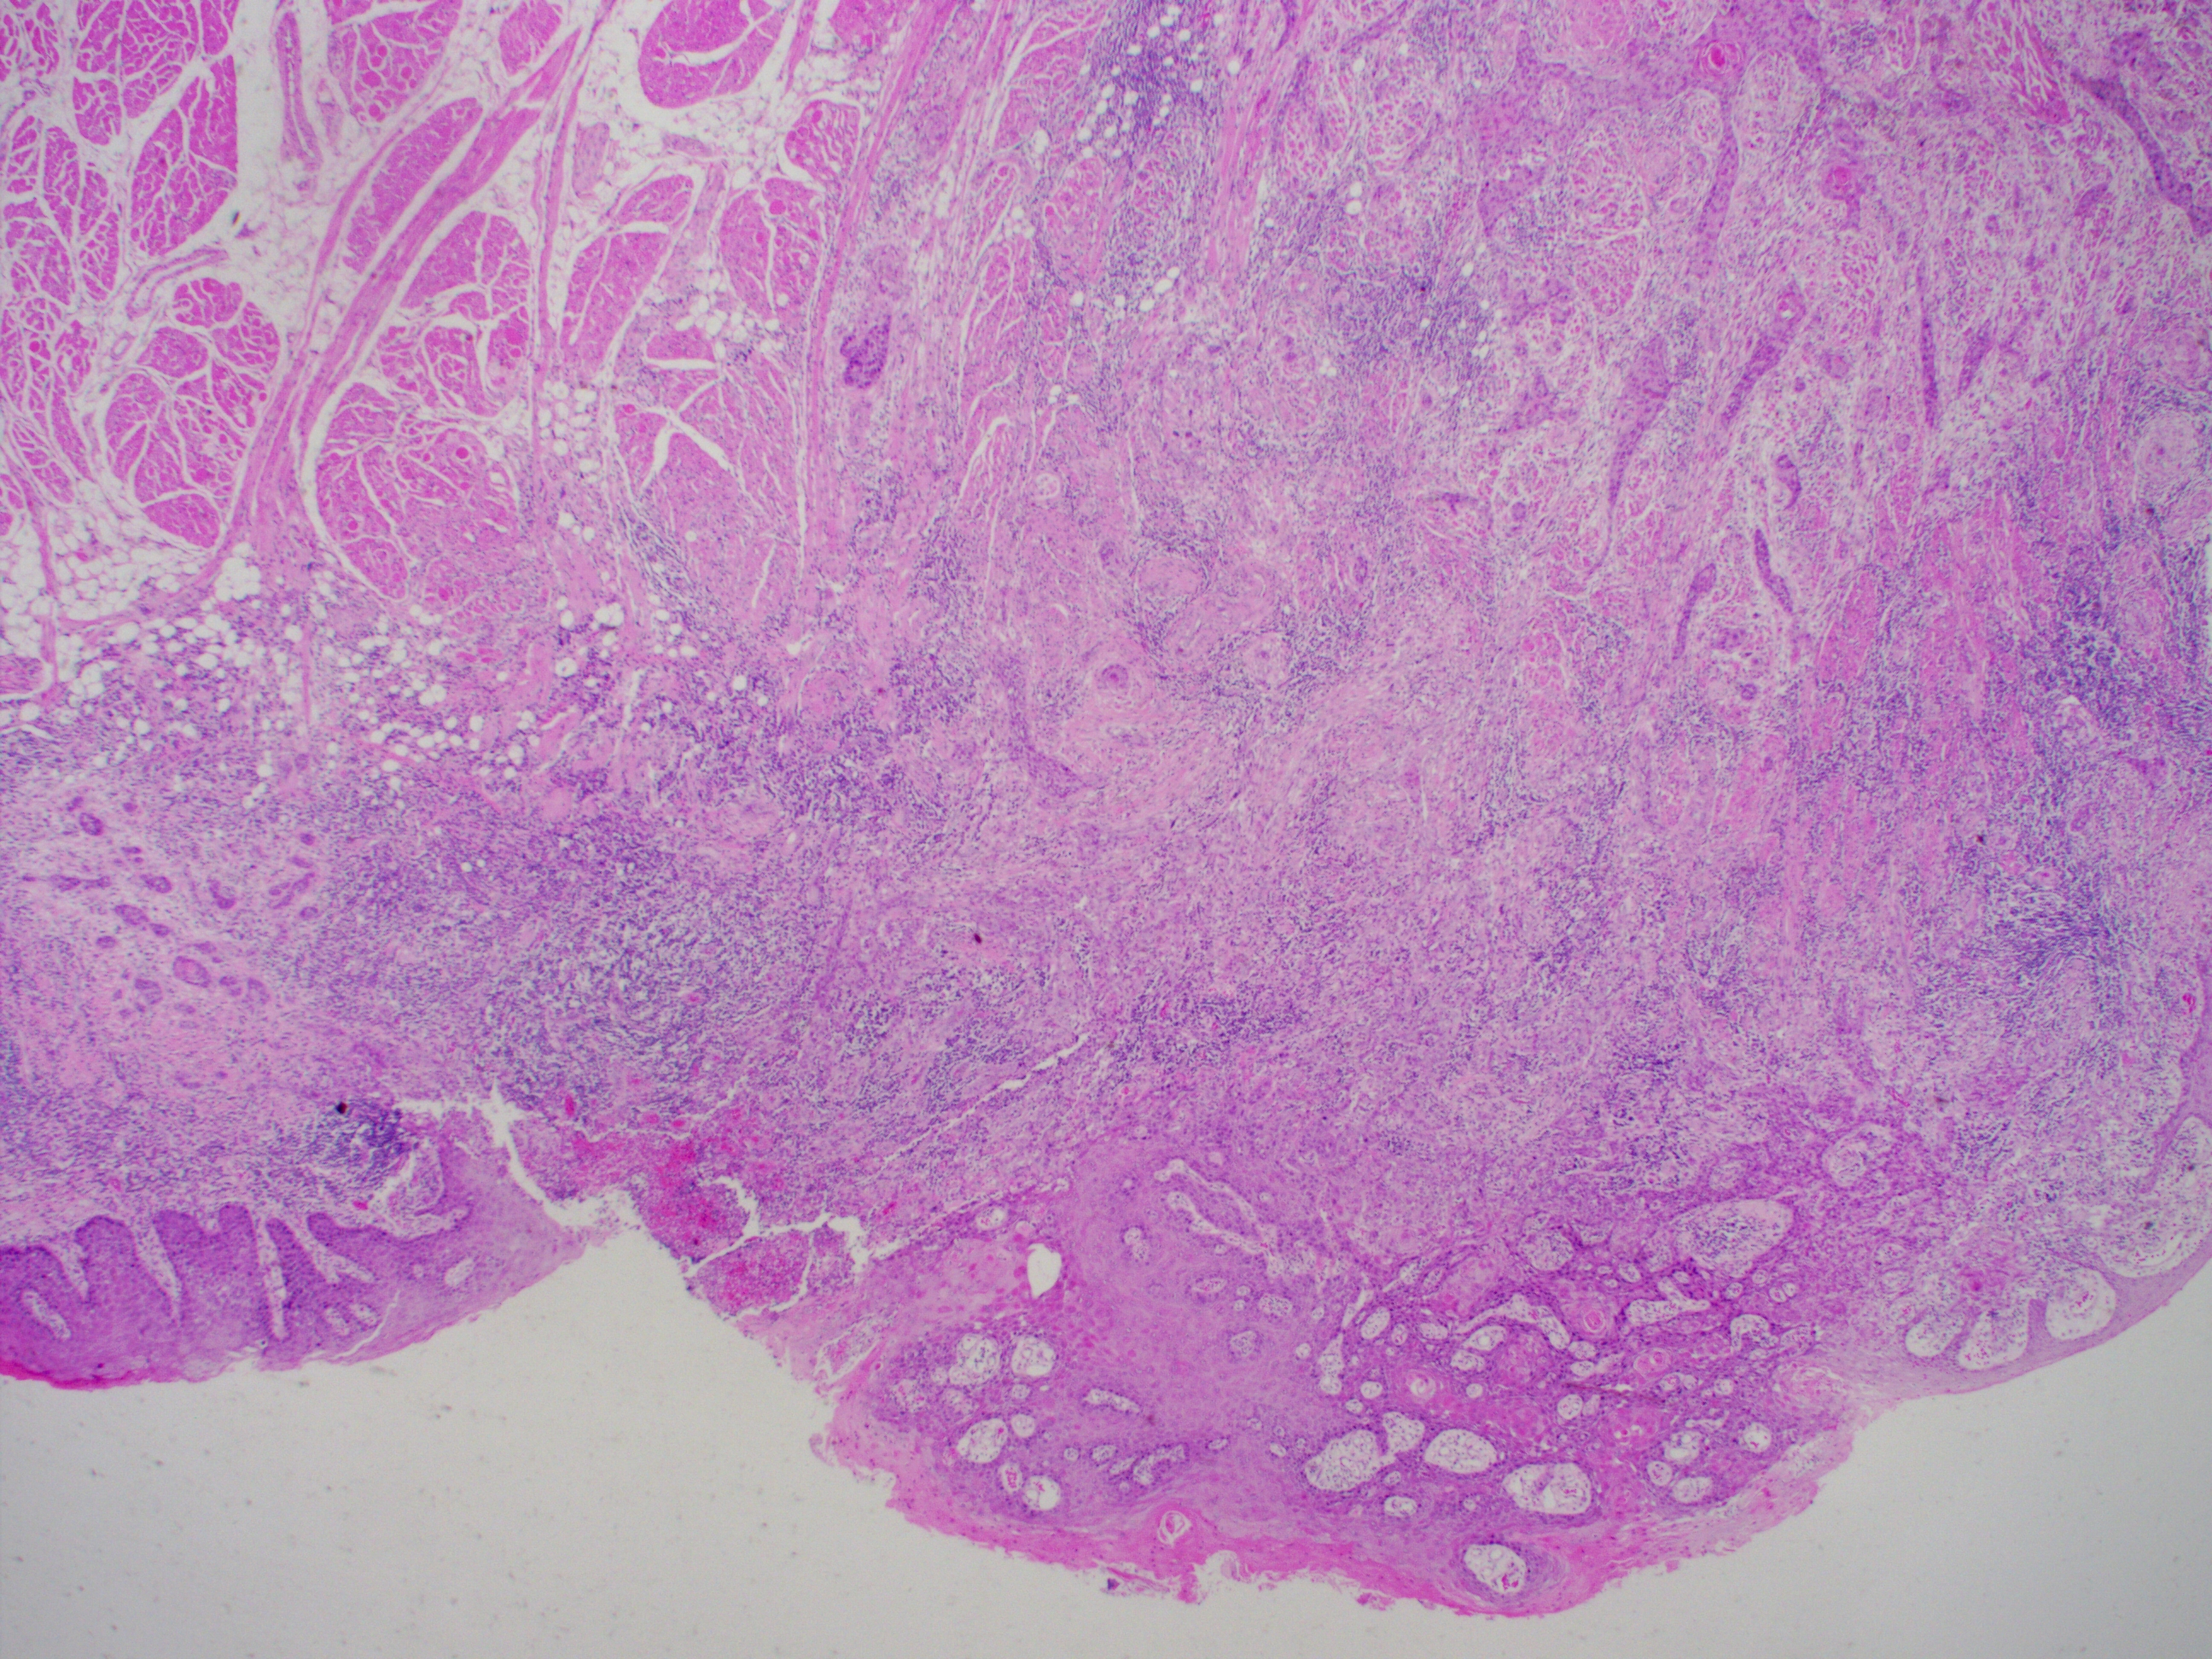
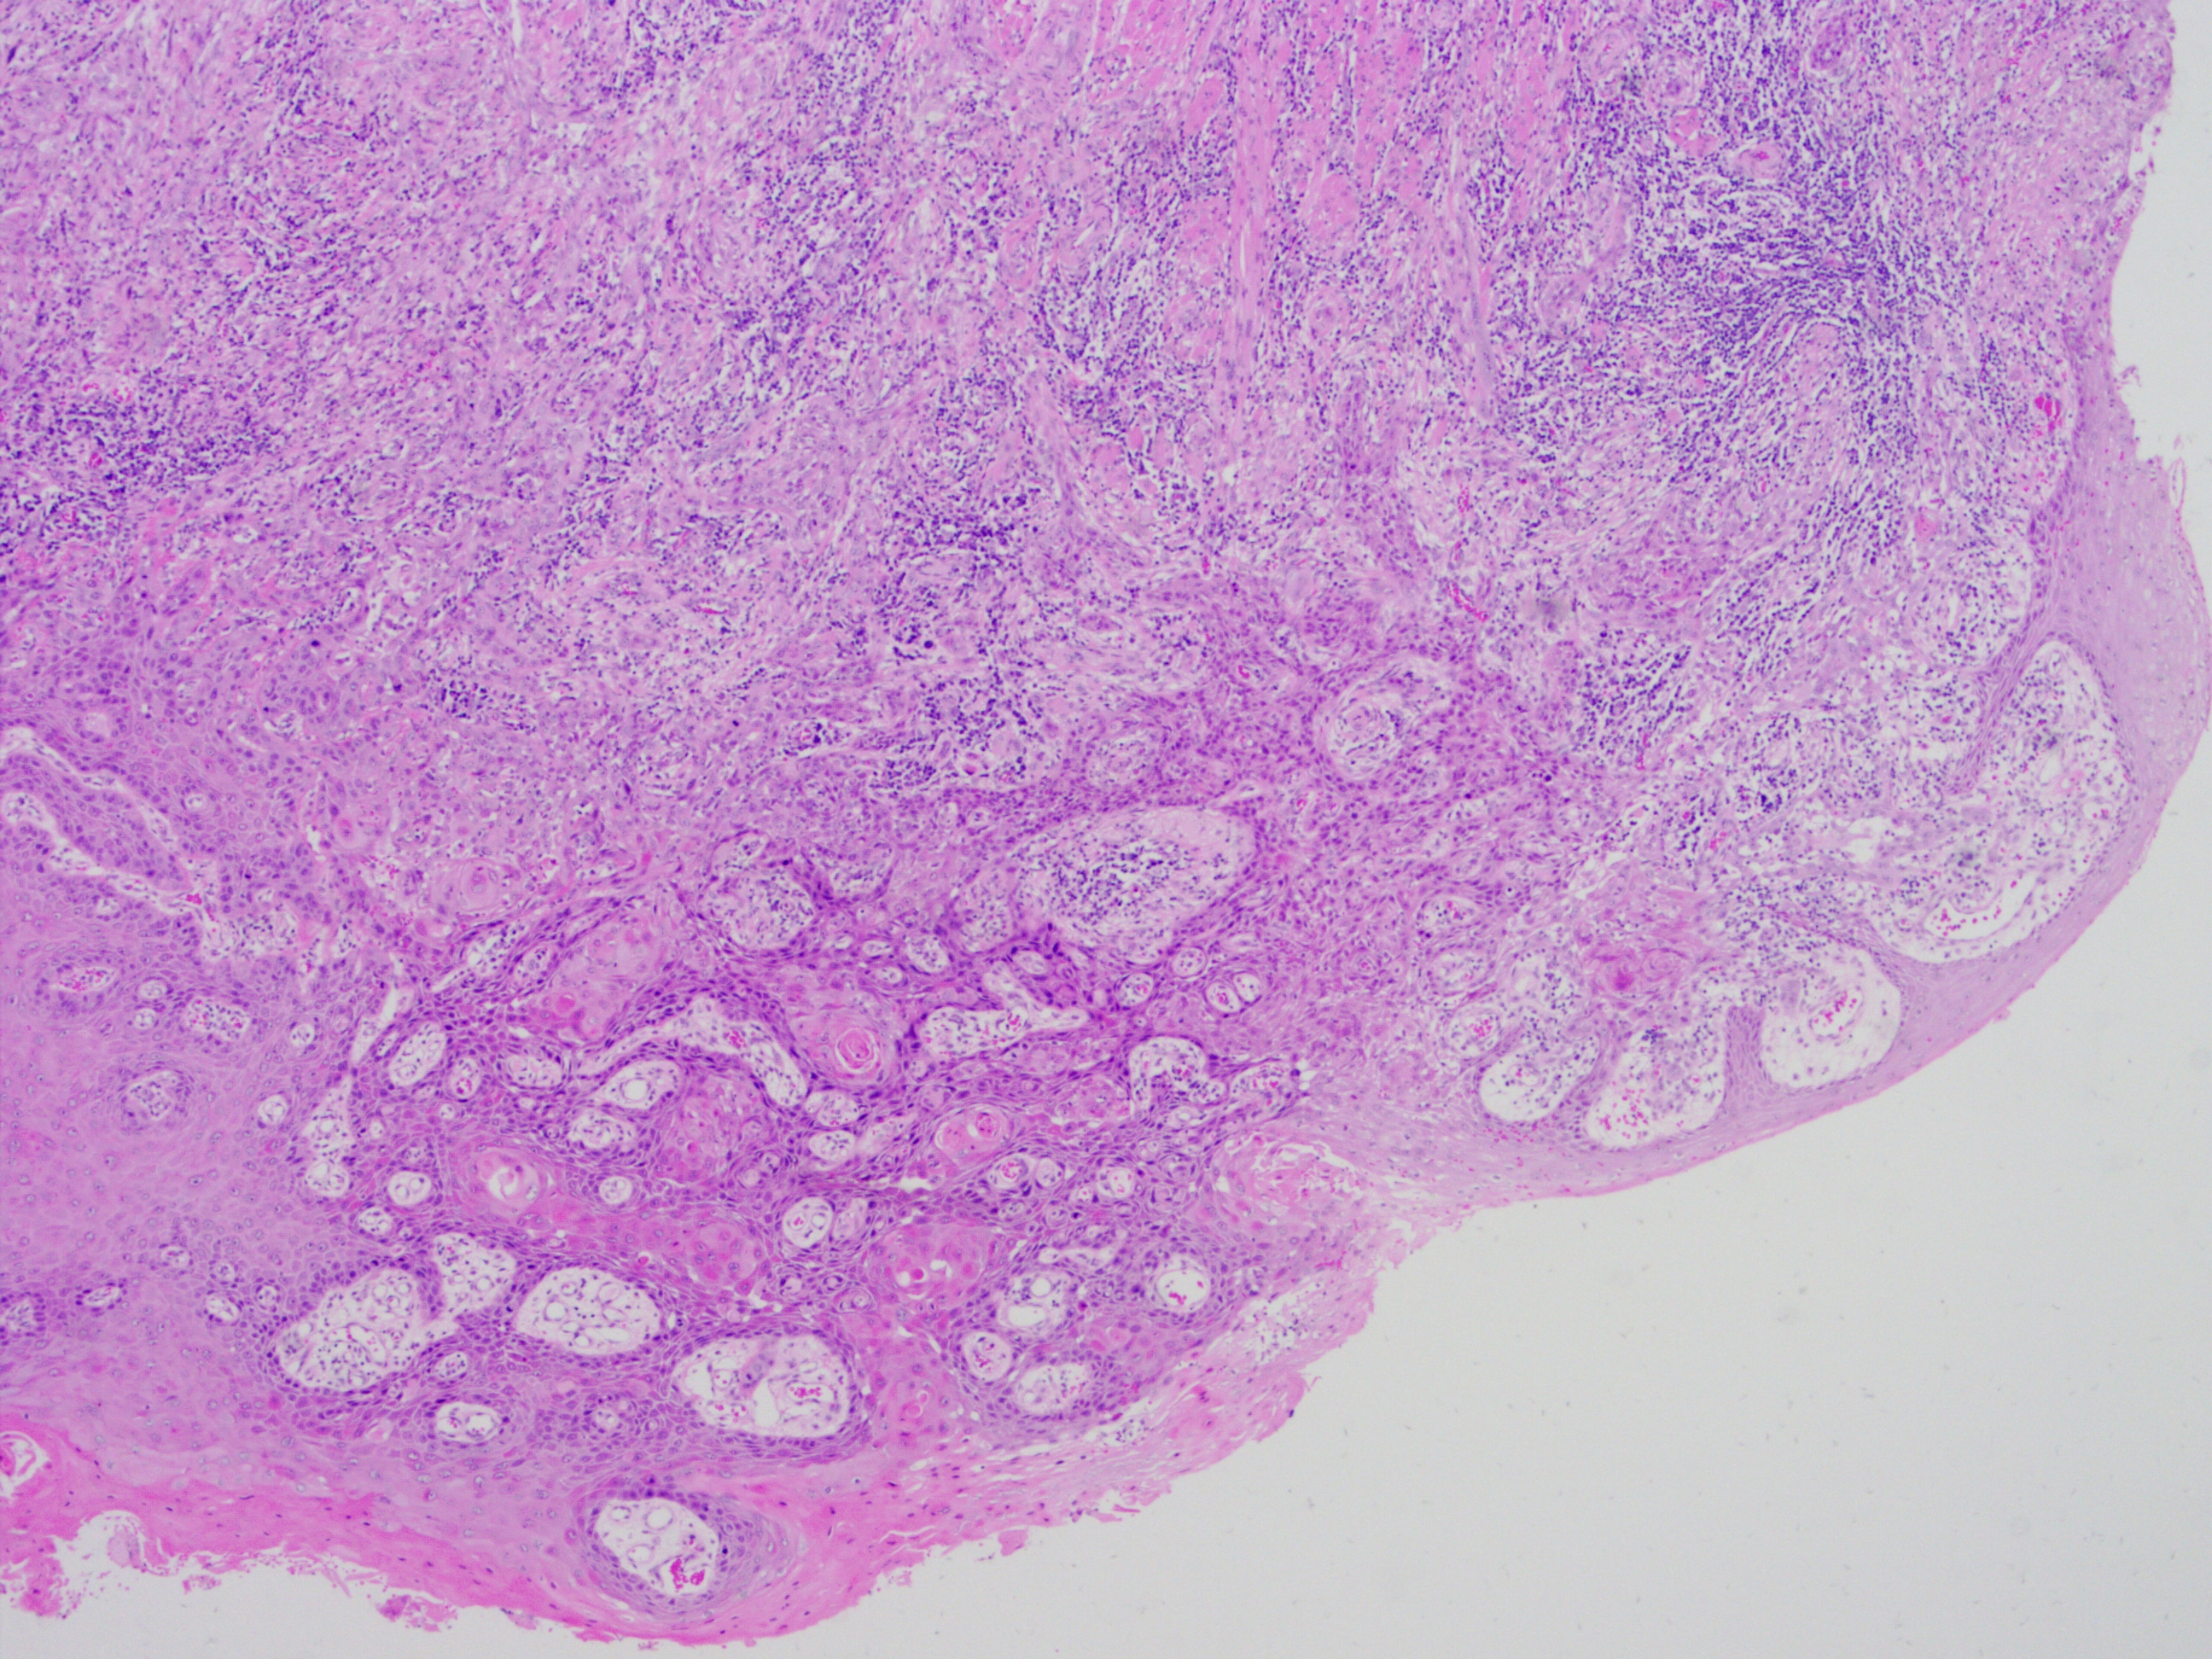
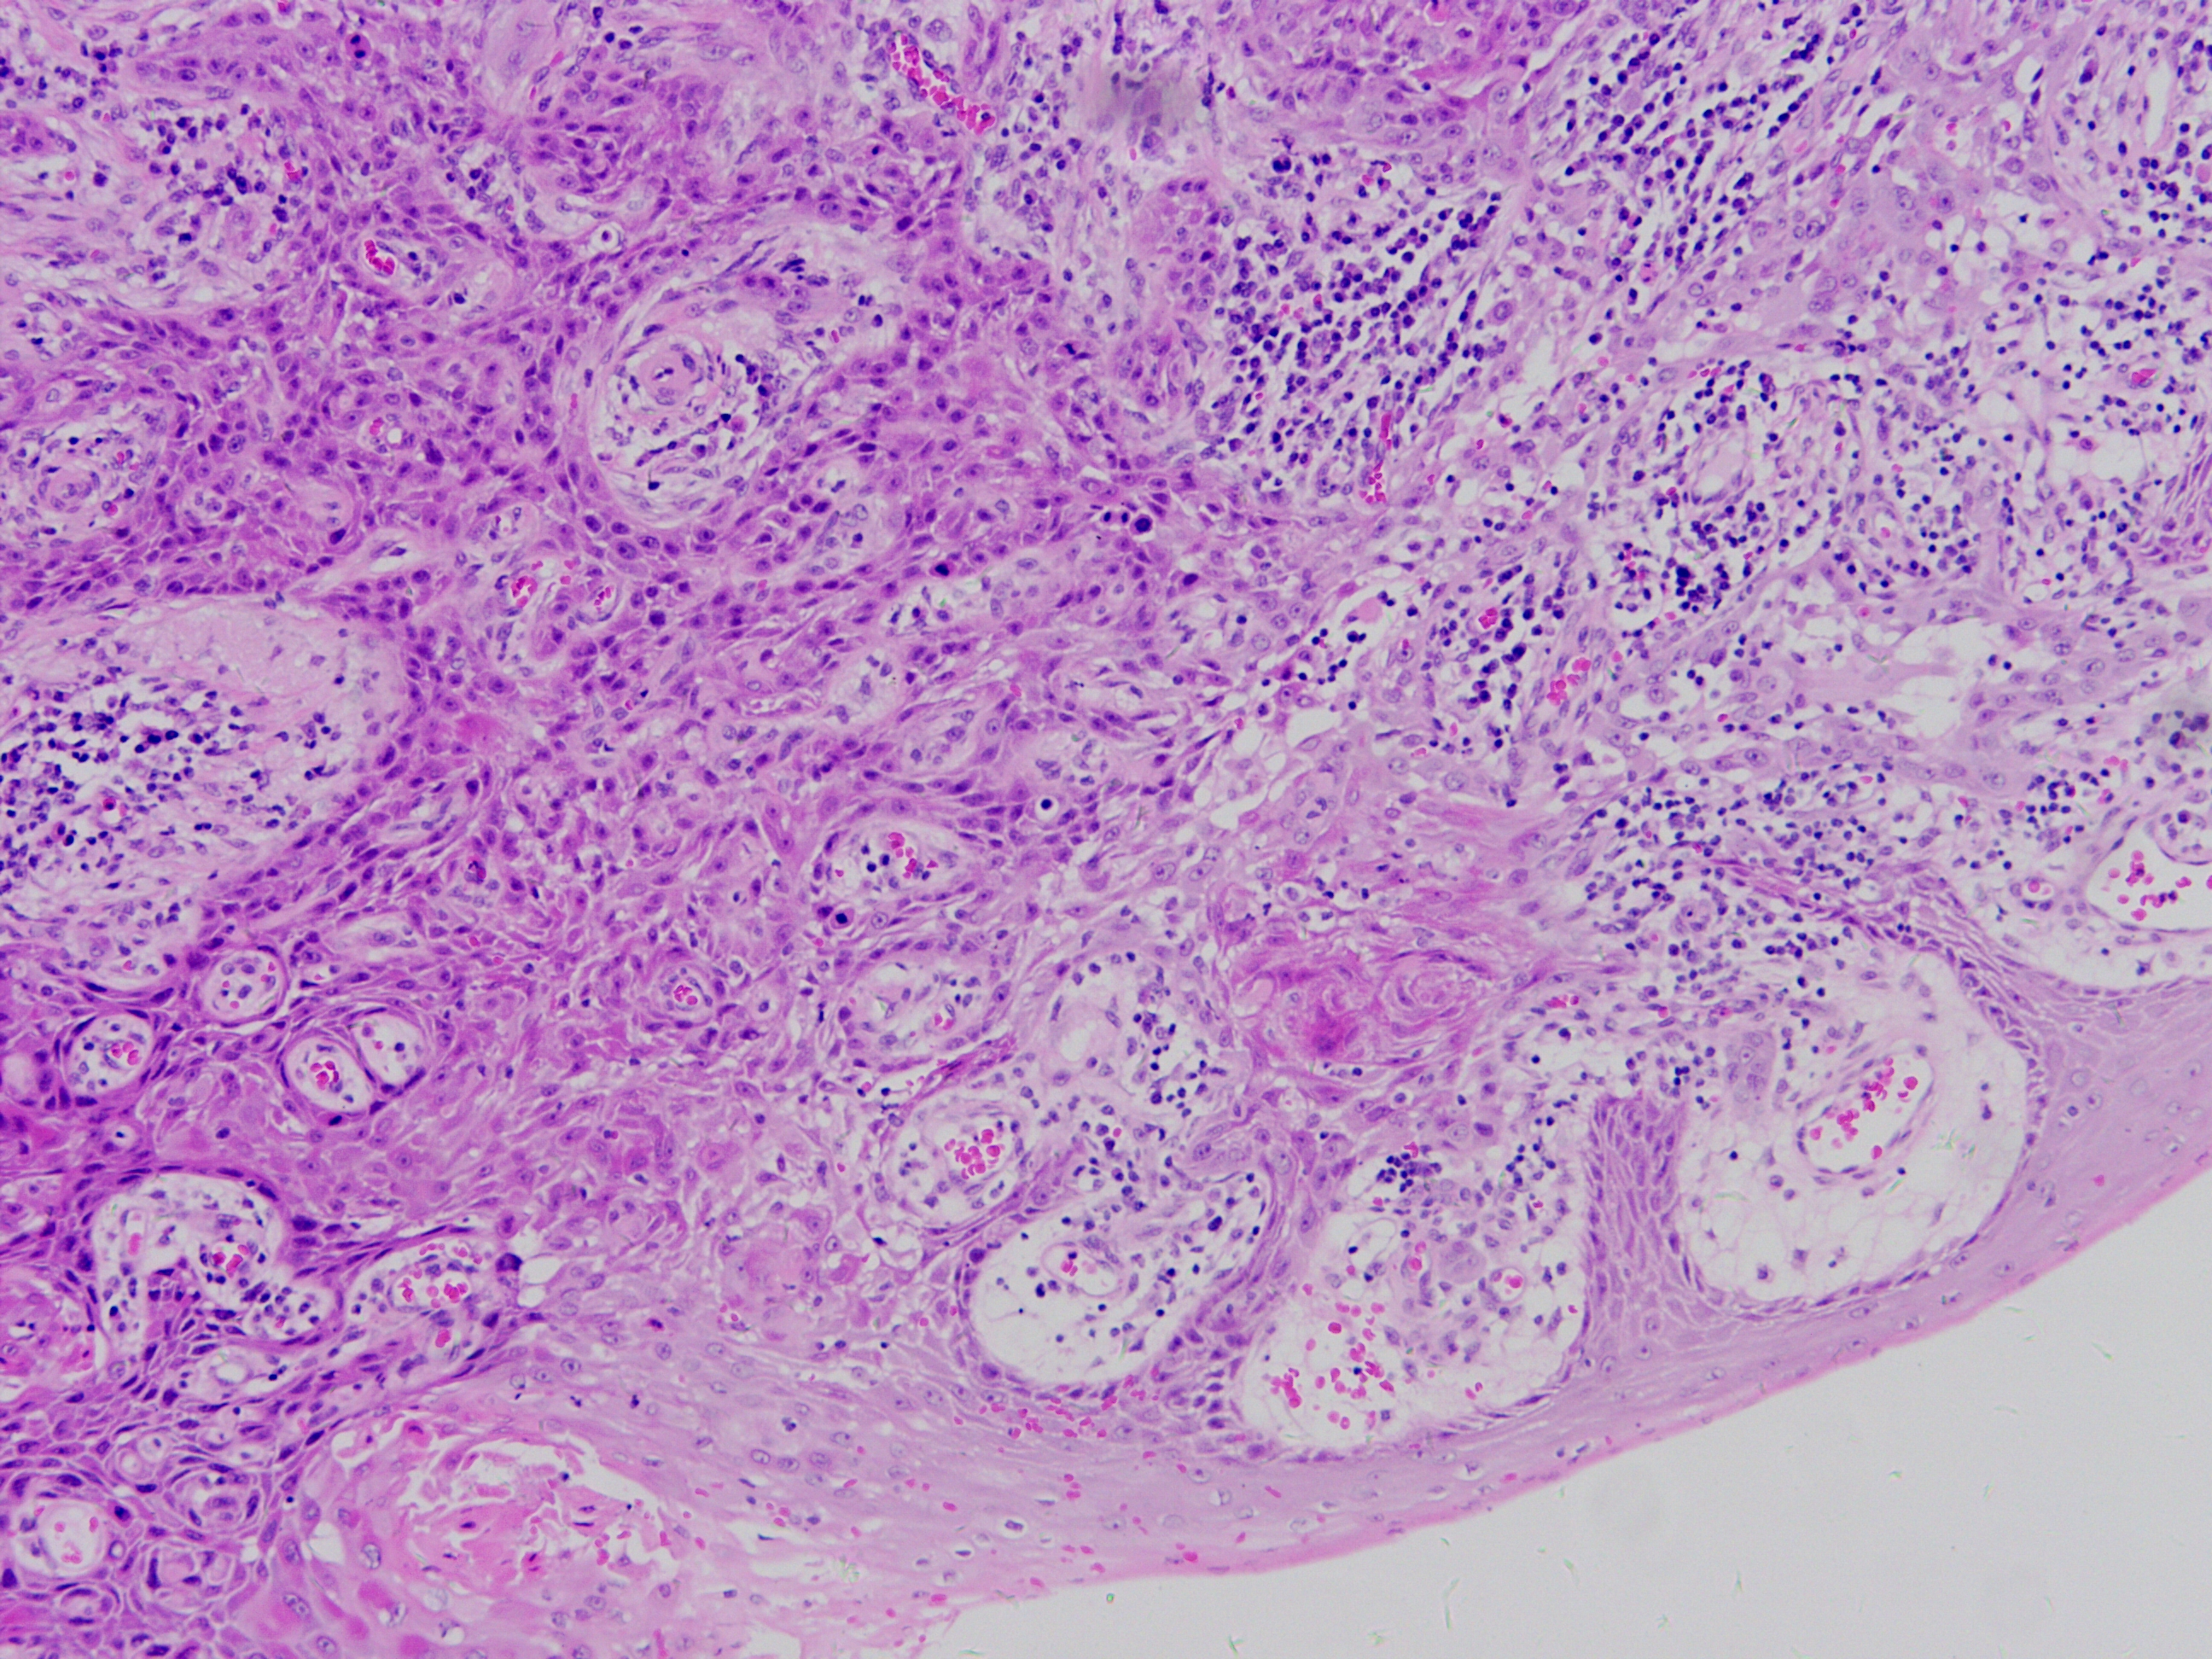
Paraffin section from the tongue, H&E: three microscope photos from the lesion at ×20, ×40 and ×100, in that order.
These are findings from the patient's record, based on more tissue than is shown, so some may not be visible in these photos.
Pathology gave a diagnosis of squamous cell carcinoma (SCC), well differentiated. No evidence of intravascular tumor emboli, perineural invasion (PNI) or metastasis to head and neck lymph nodes is recorded. The resection margin was negative.